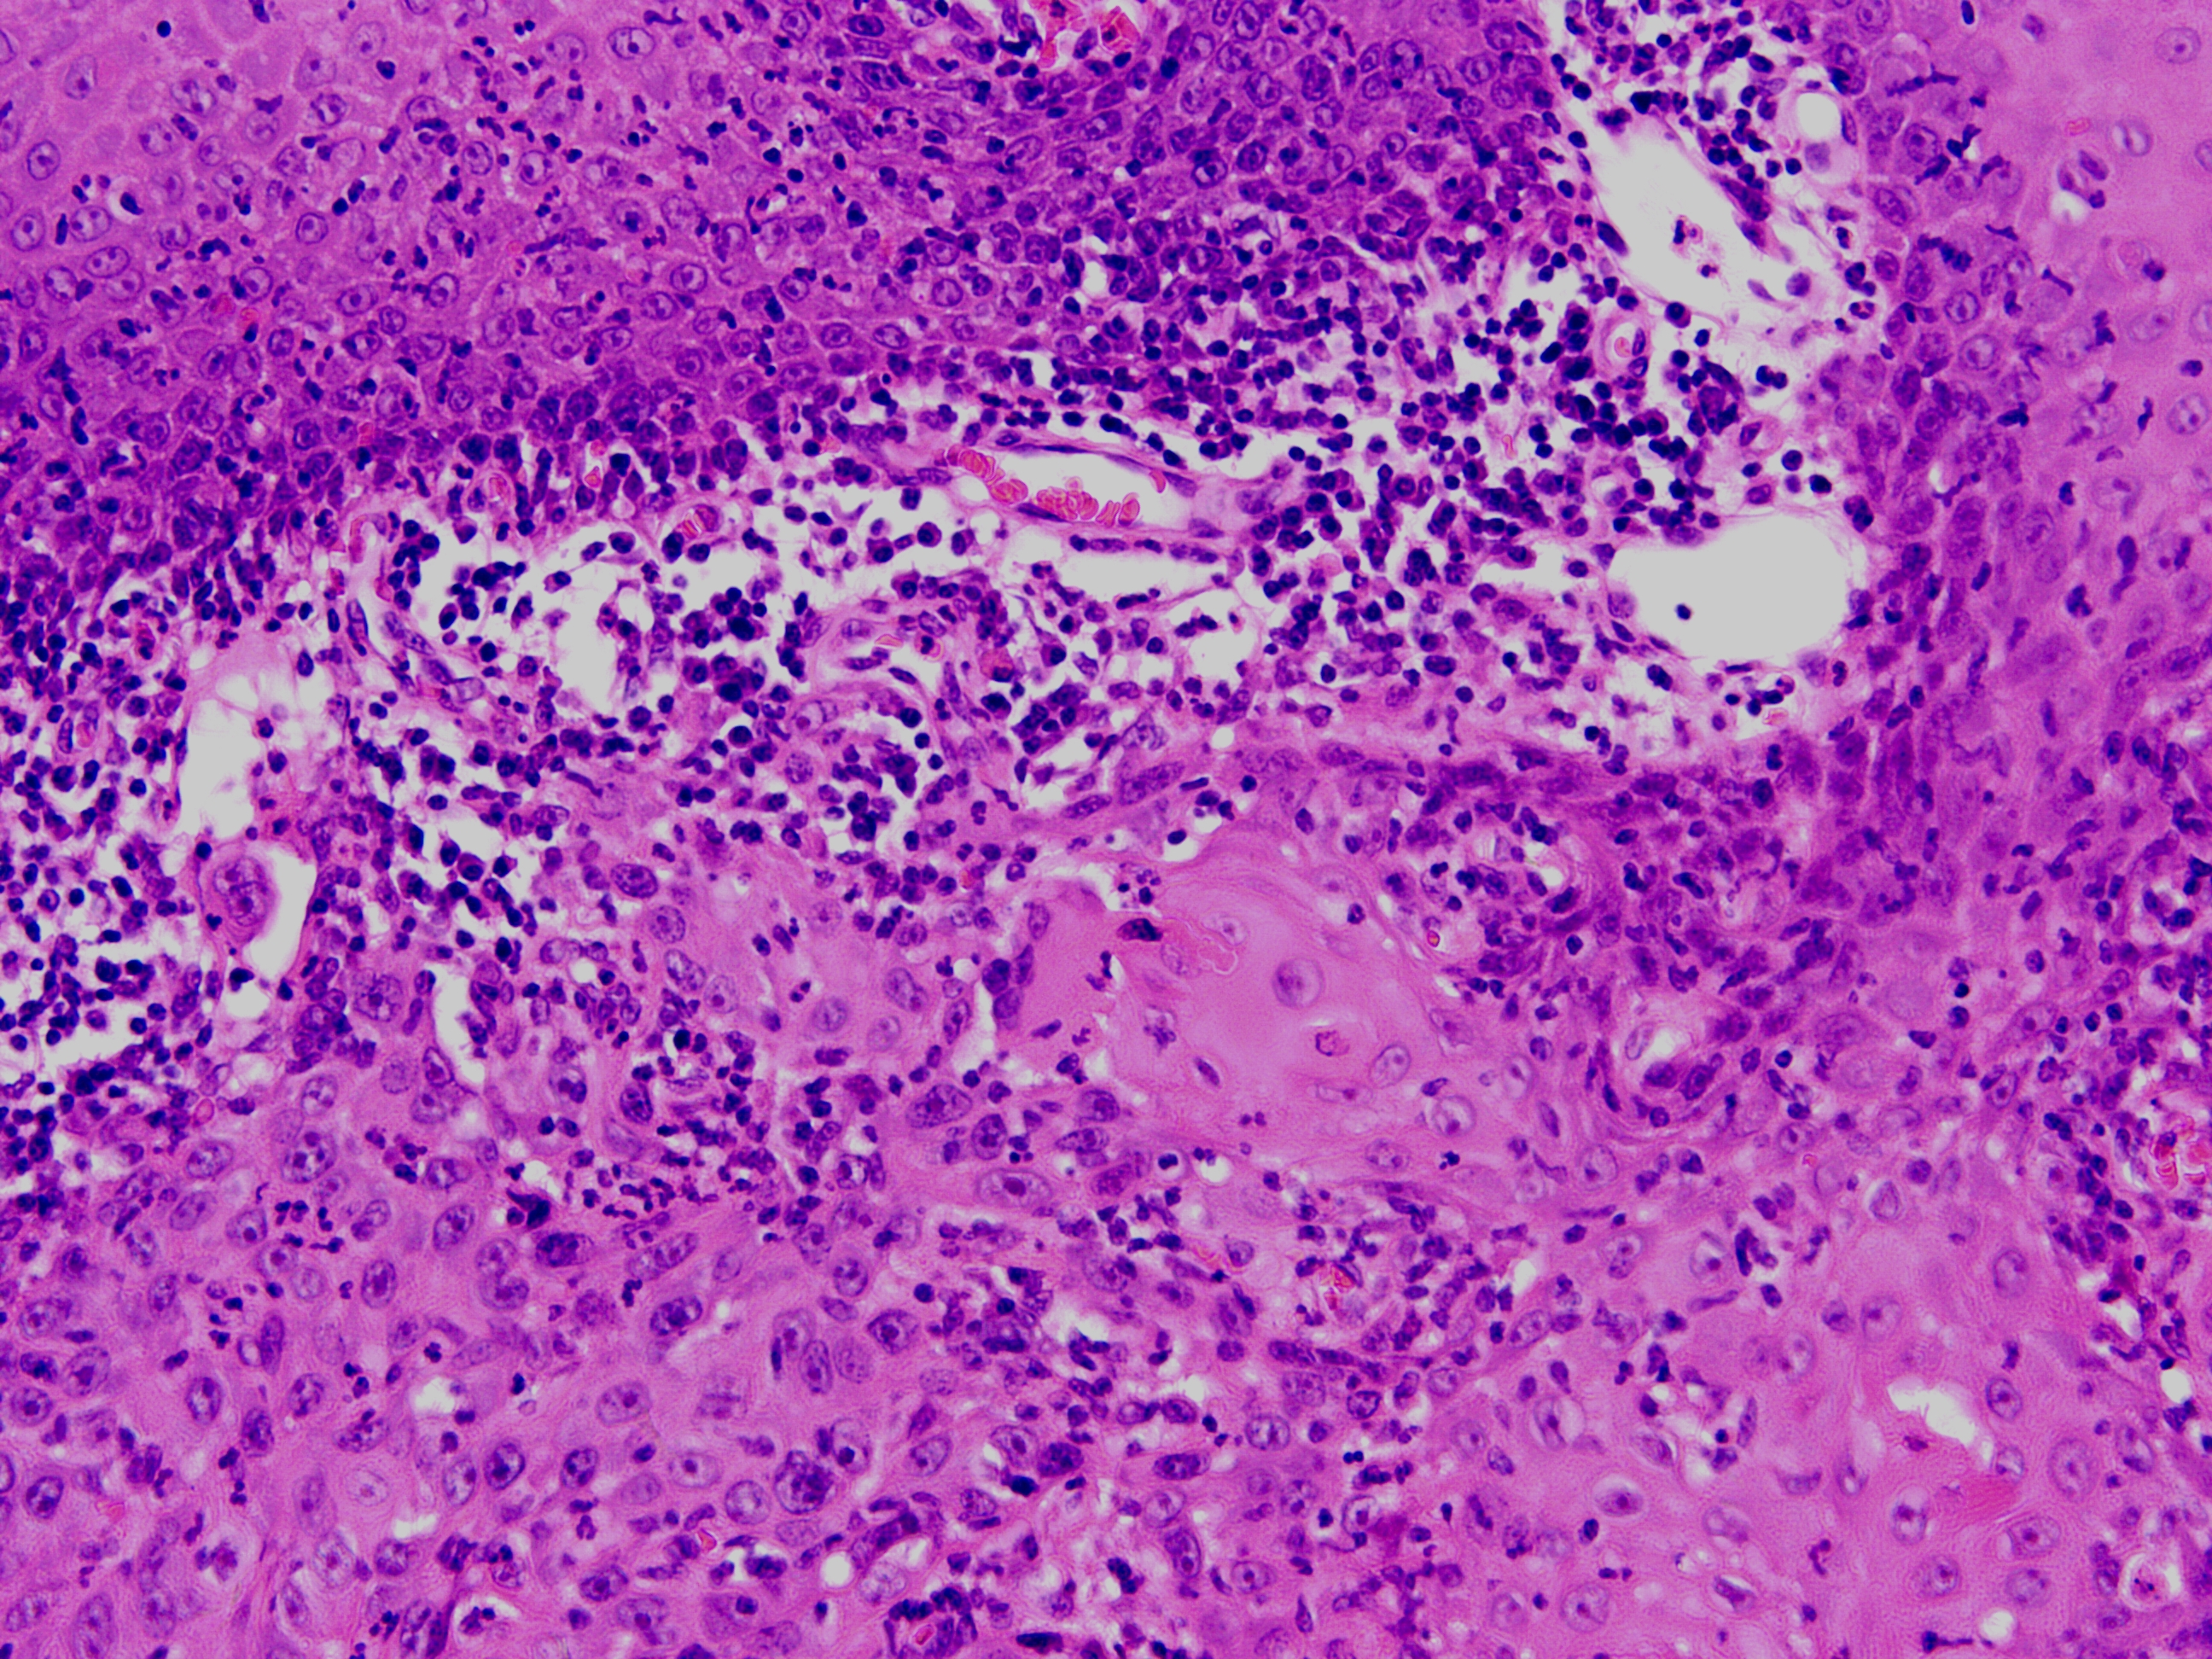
View 1: ×200.
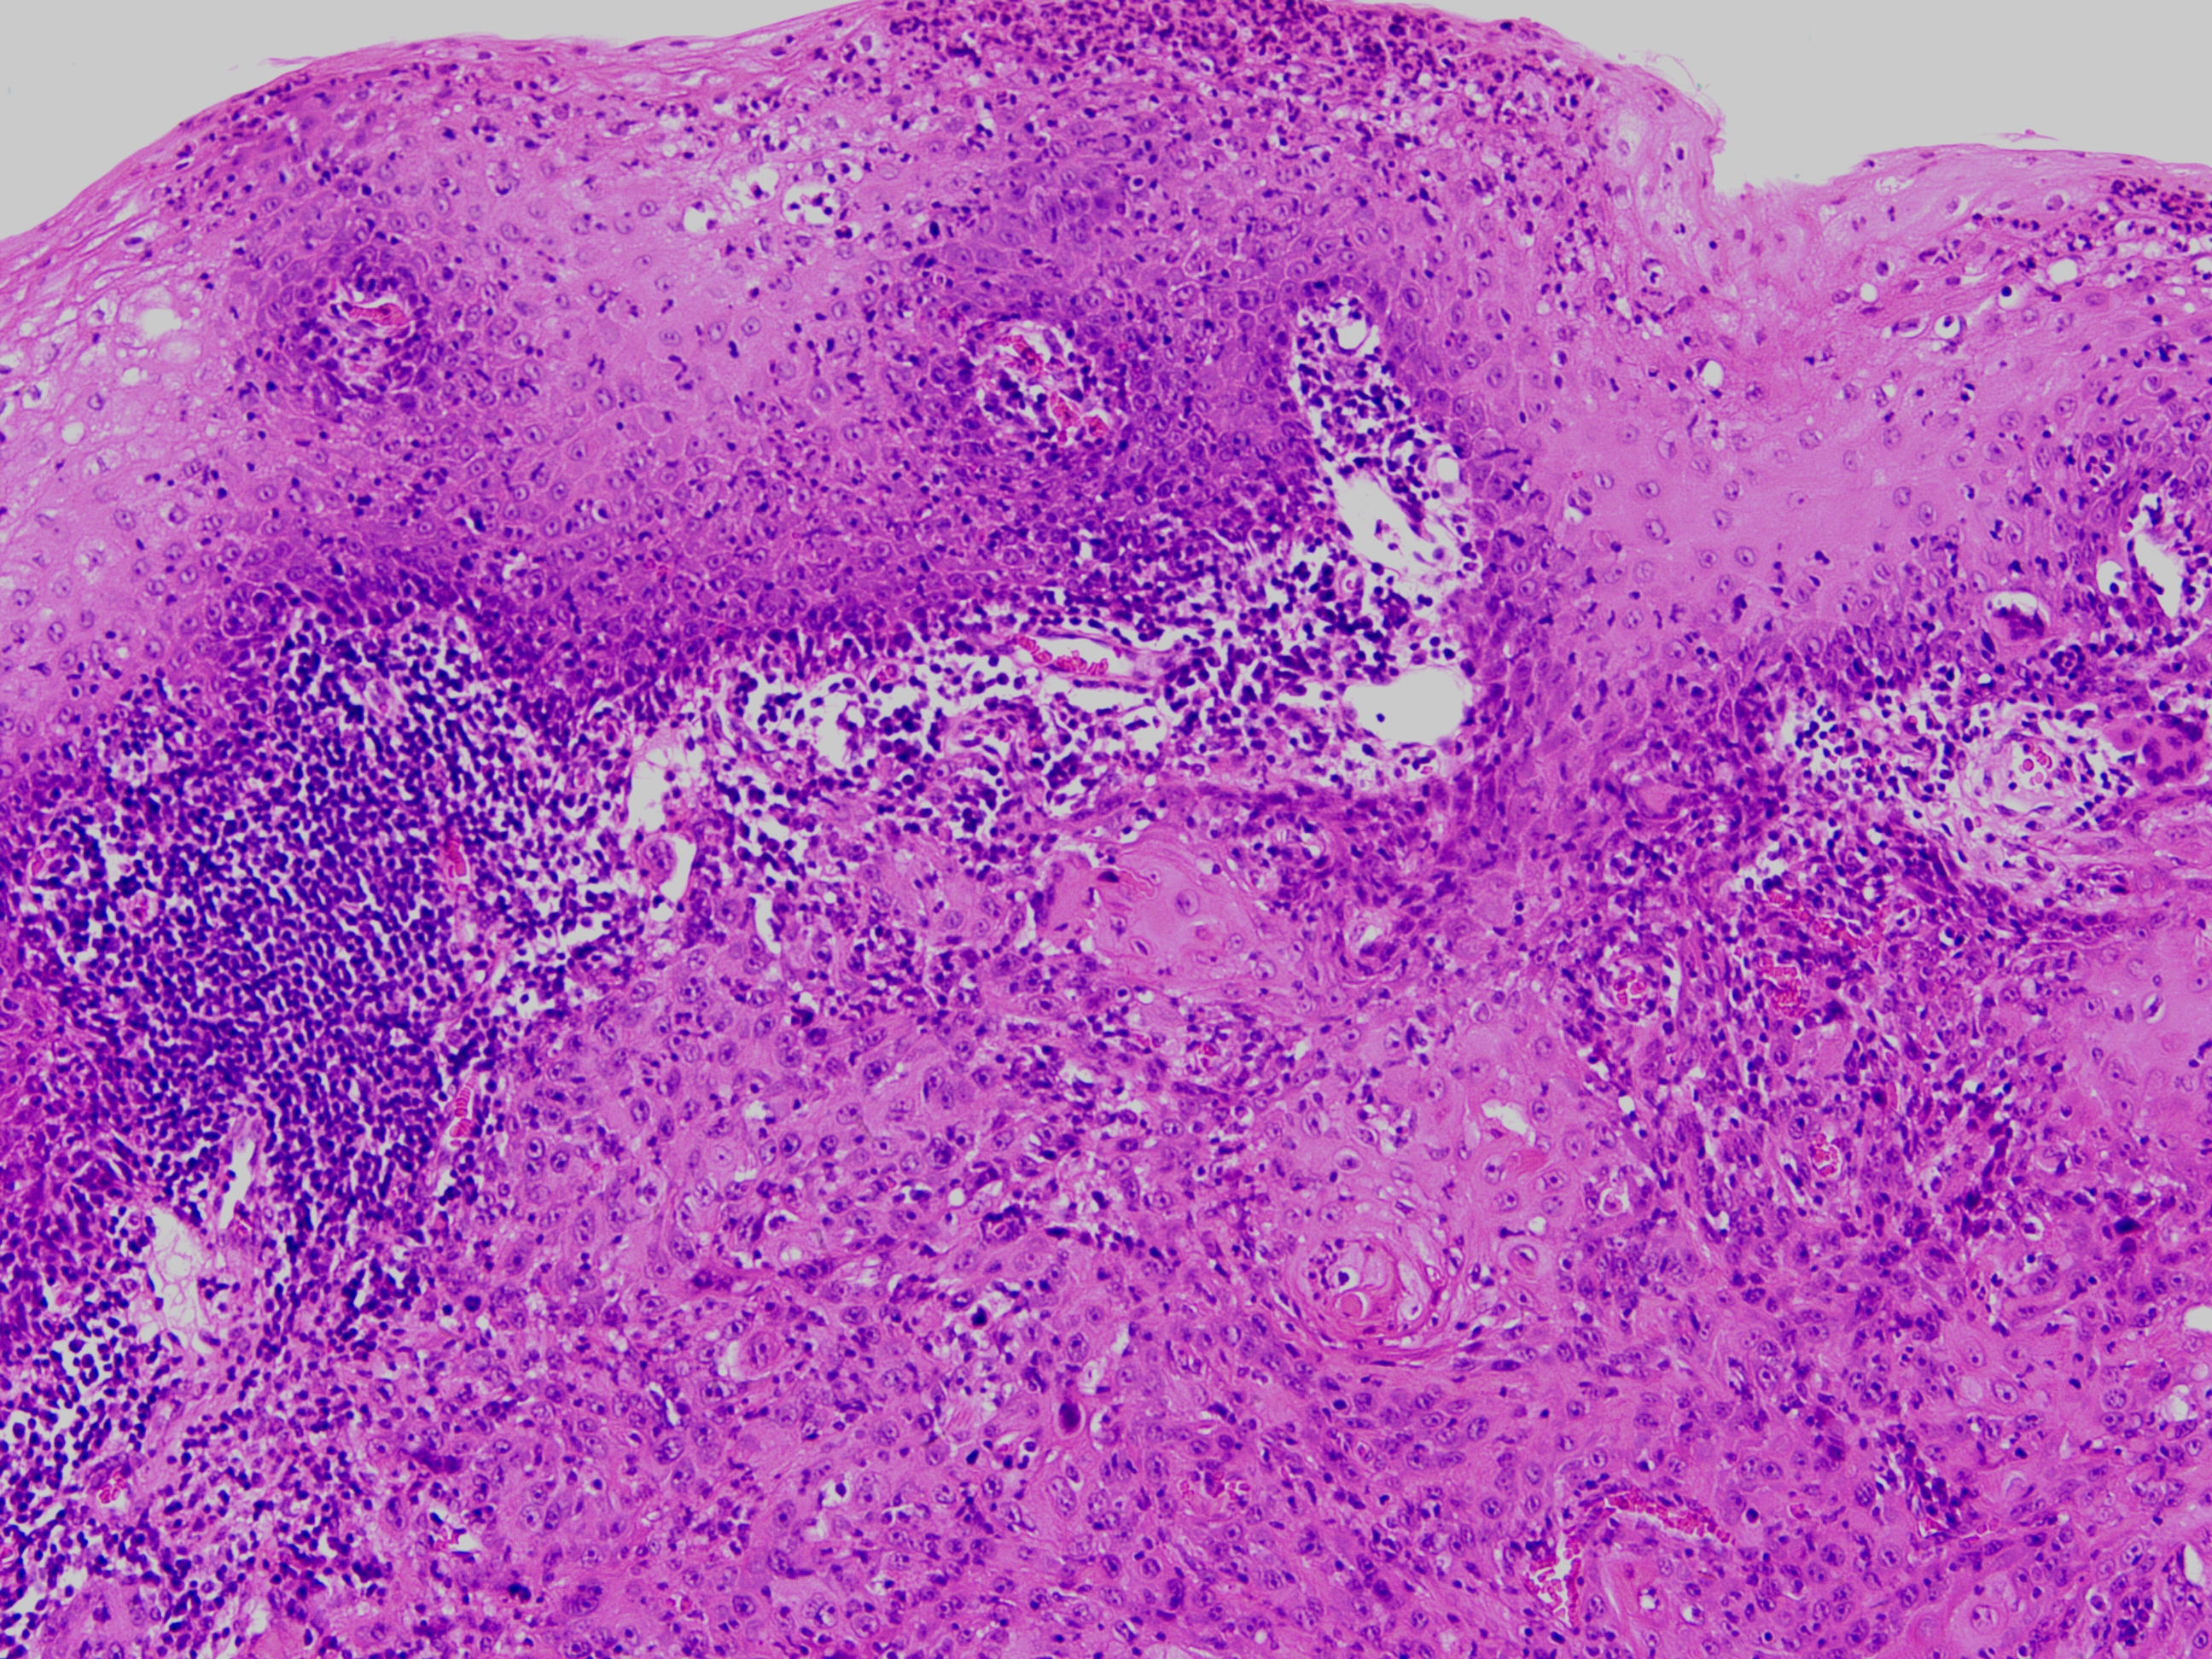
View 2: ×100.
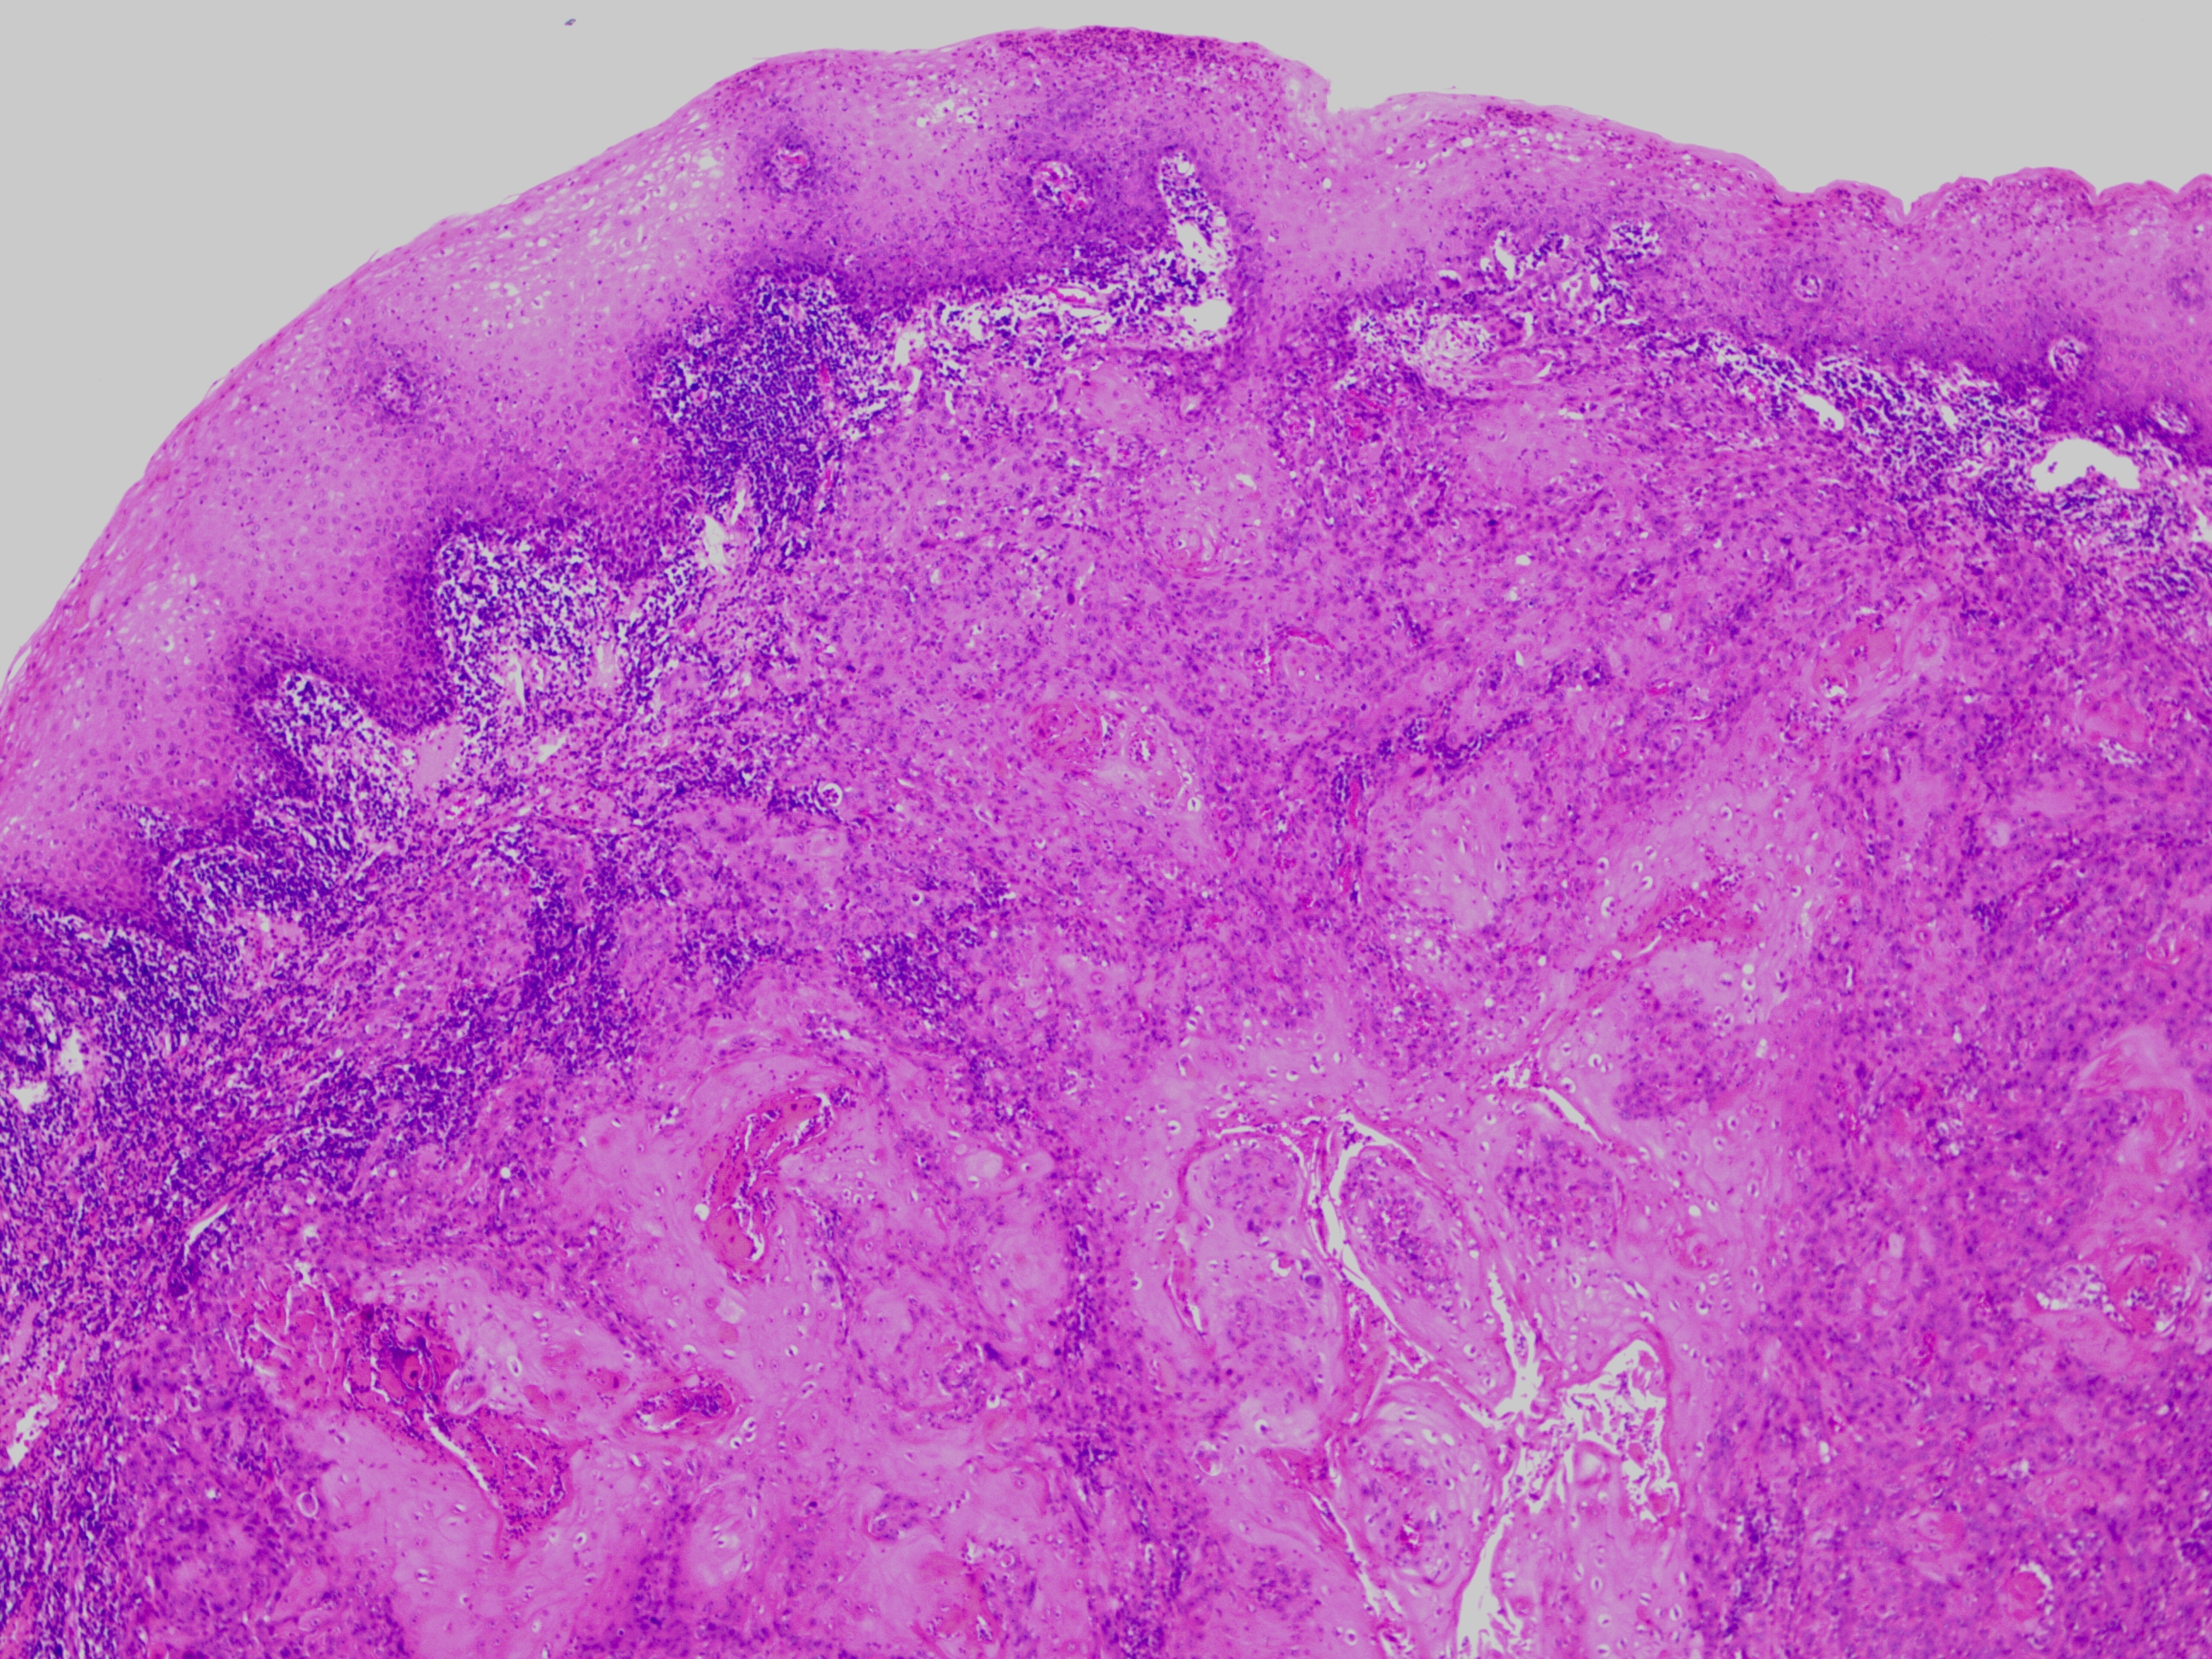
View 3: ×40.
Formalin-fixed, paraffin-embedded tissue from the tongue, stained with H&E; three views of one area from the tumor.
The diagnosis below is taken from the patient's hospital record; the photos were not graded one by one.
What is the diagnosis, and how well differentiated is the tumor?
Moderately differentiated oral squamous cell carcinoma.